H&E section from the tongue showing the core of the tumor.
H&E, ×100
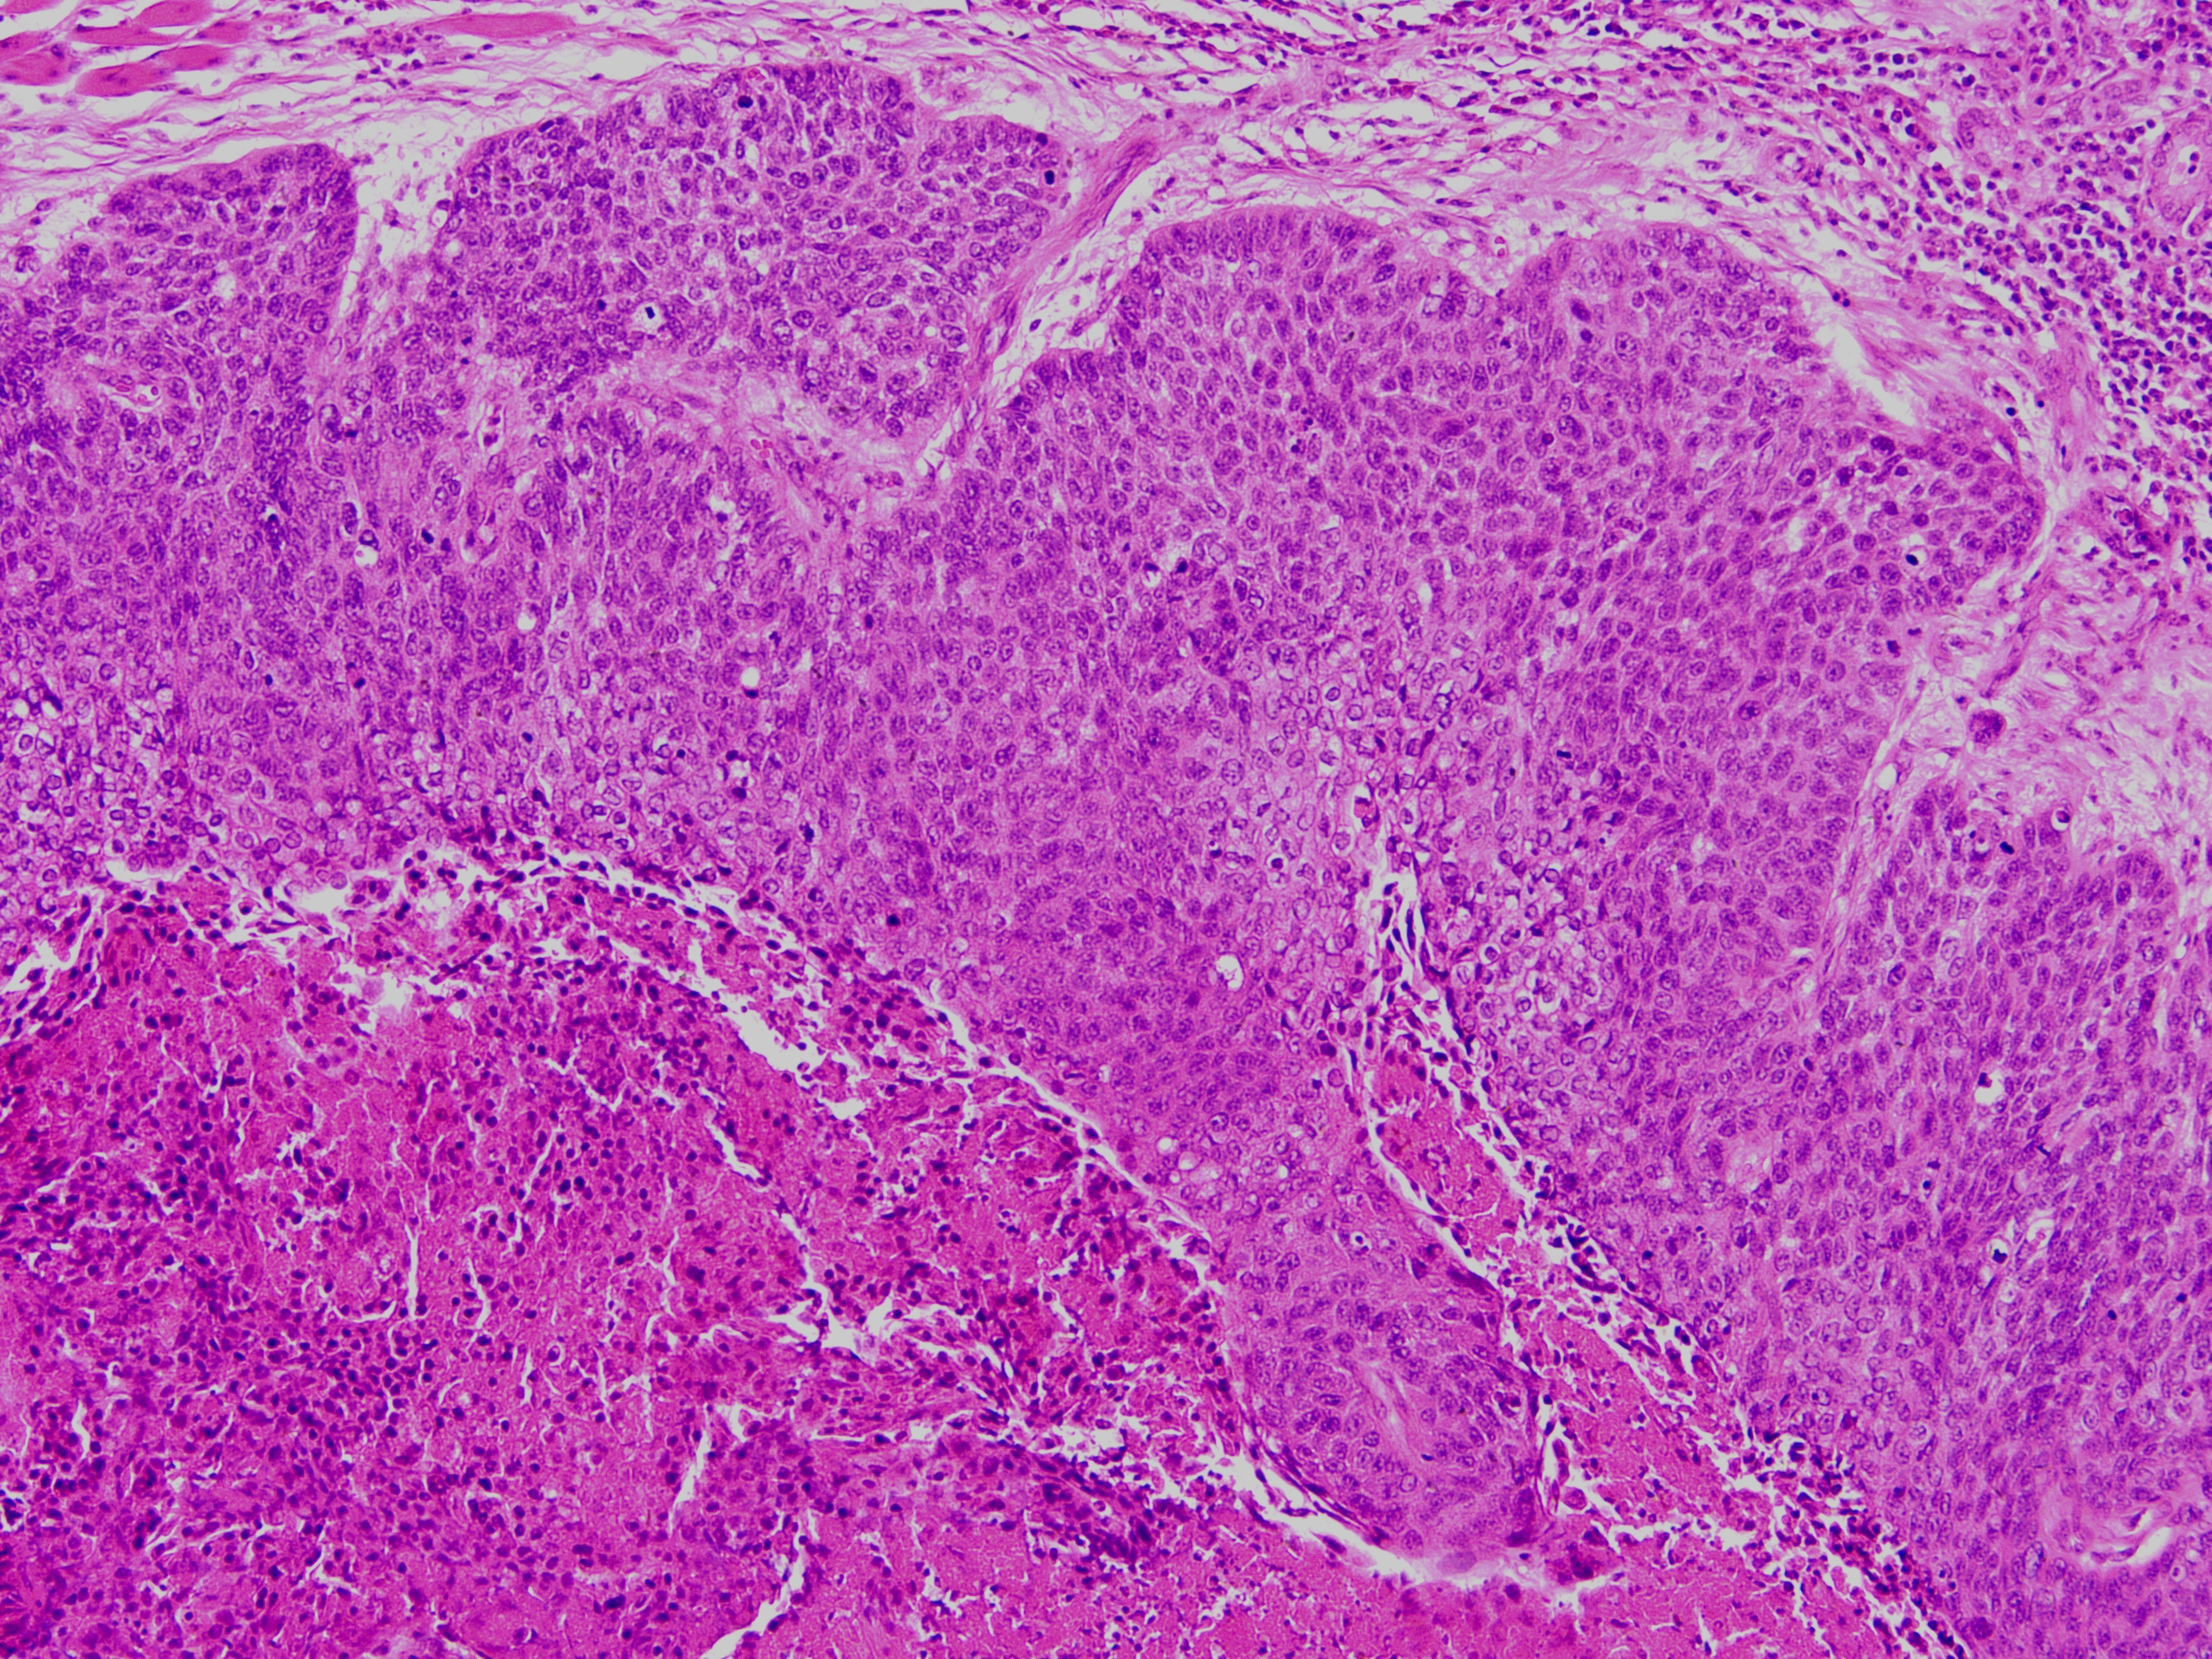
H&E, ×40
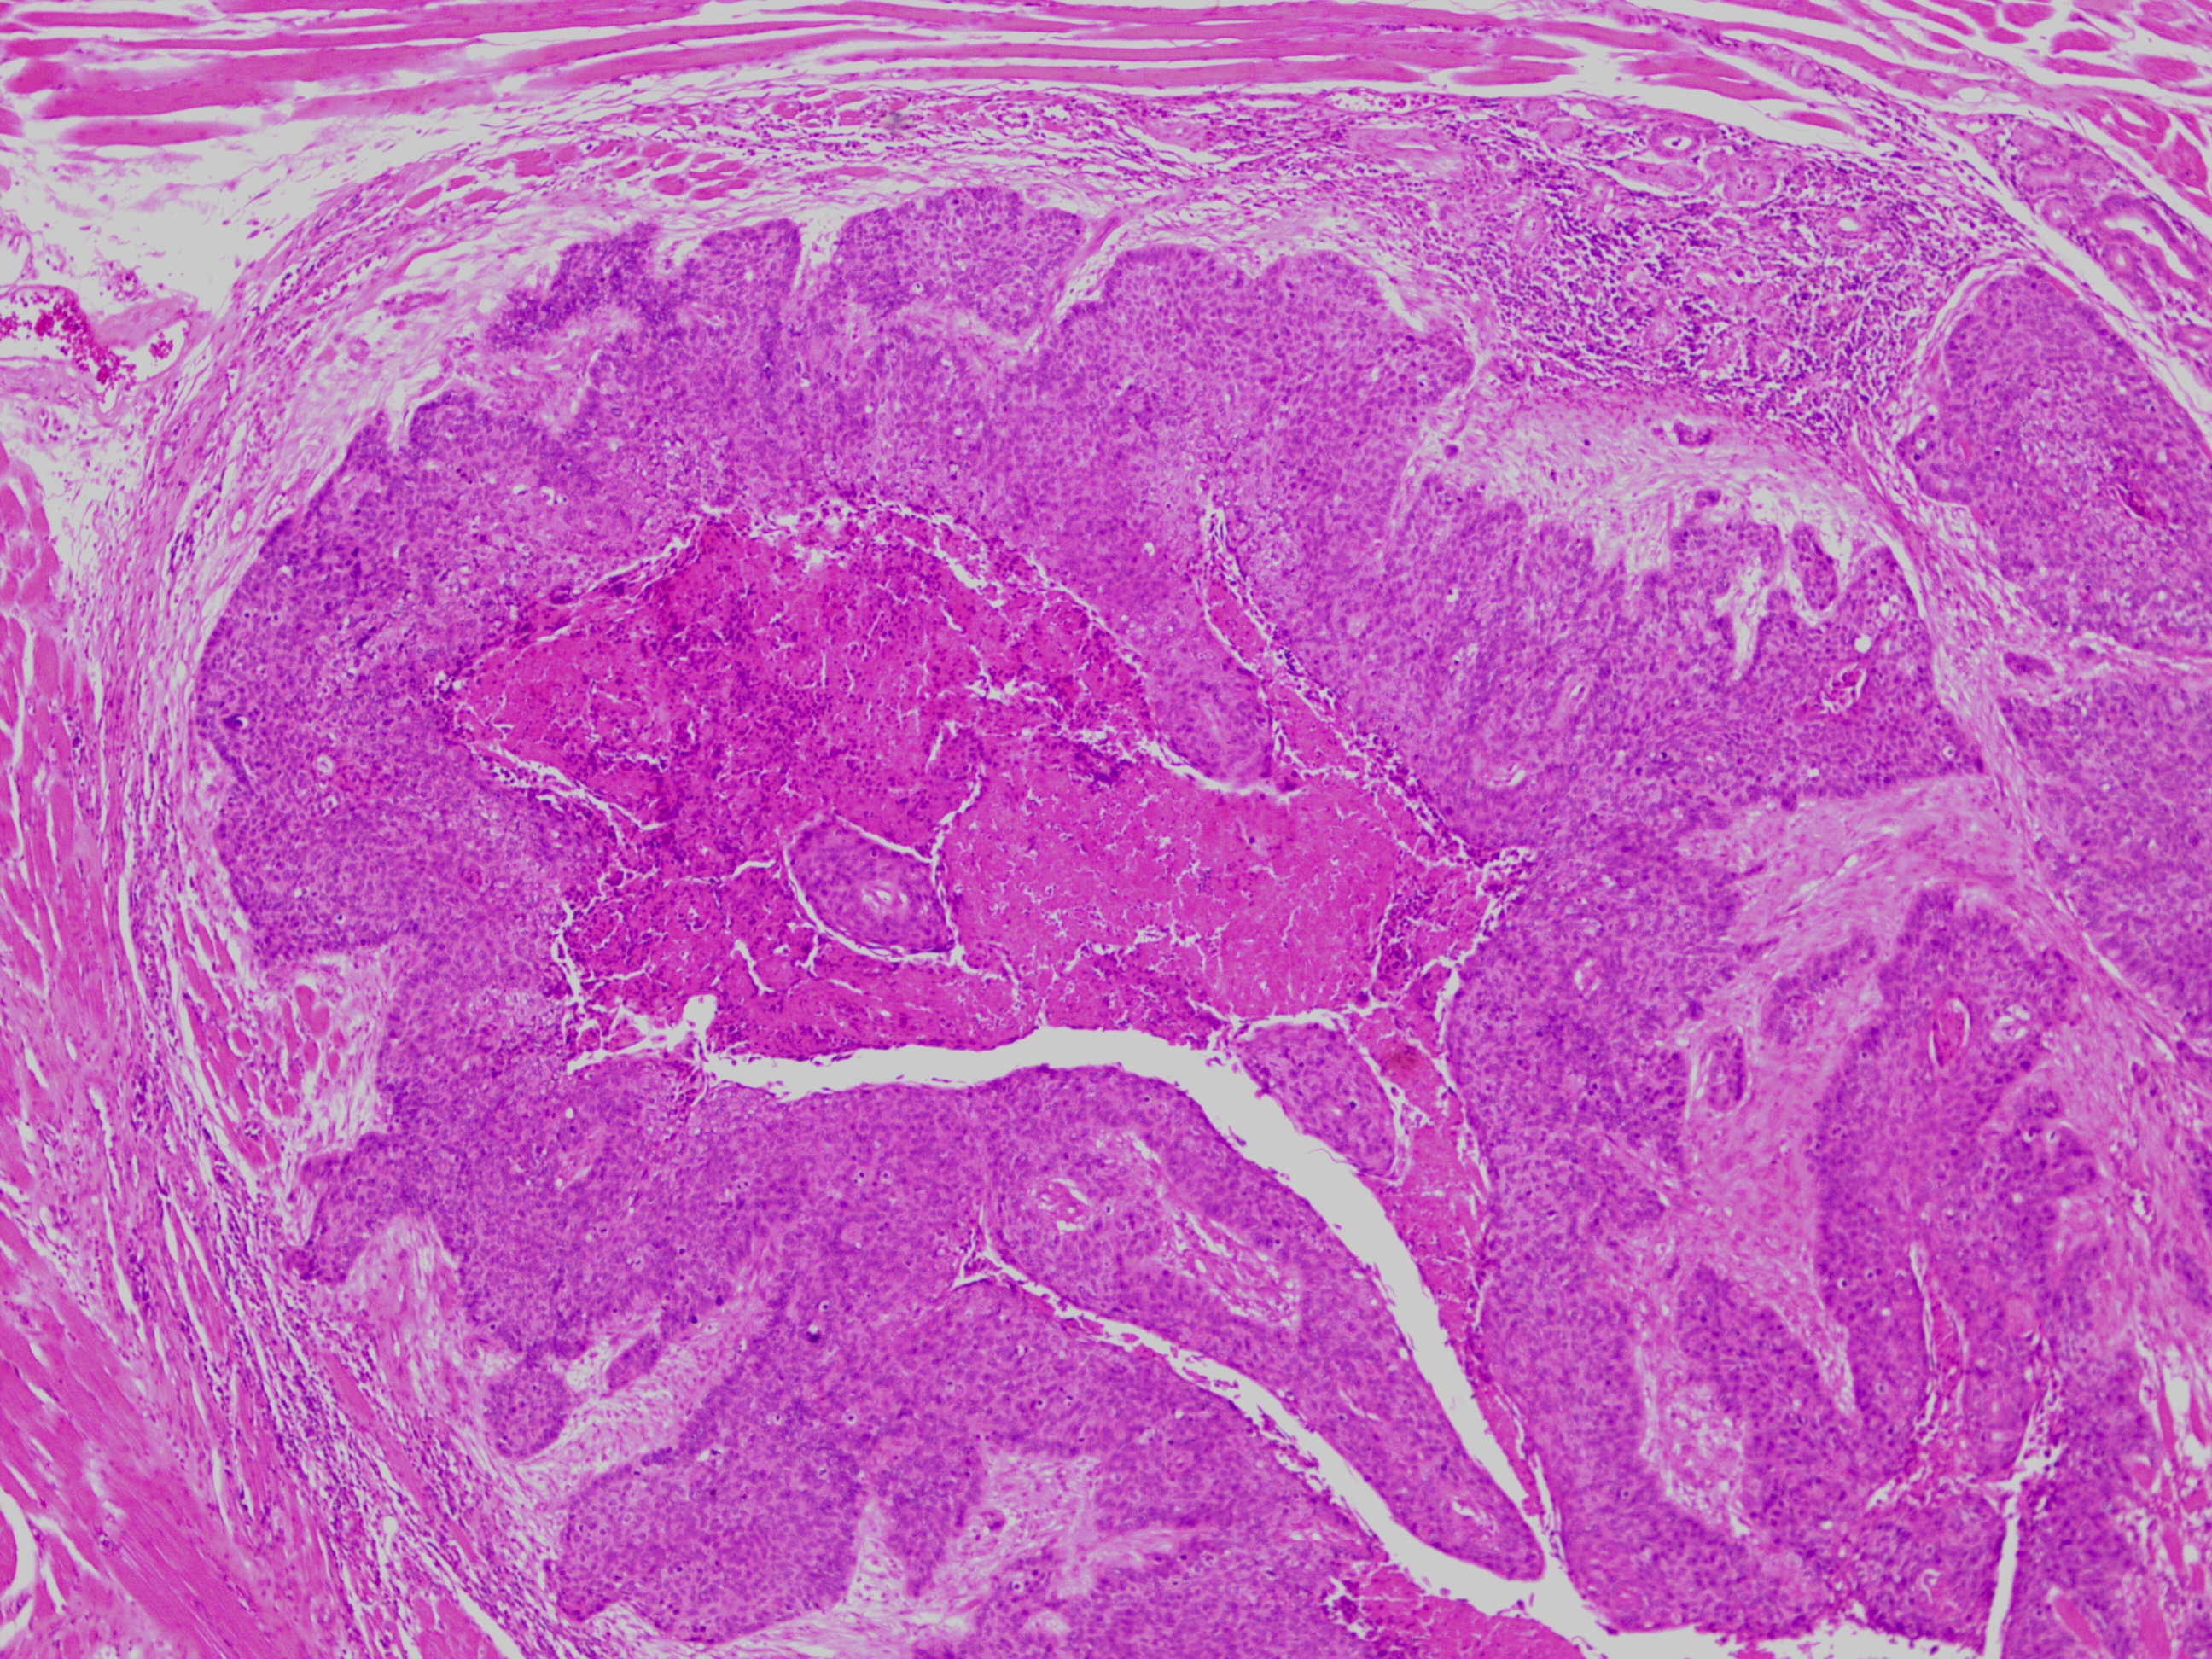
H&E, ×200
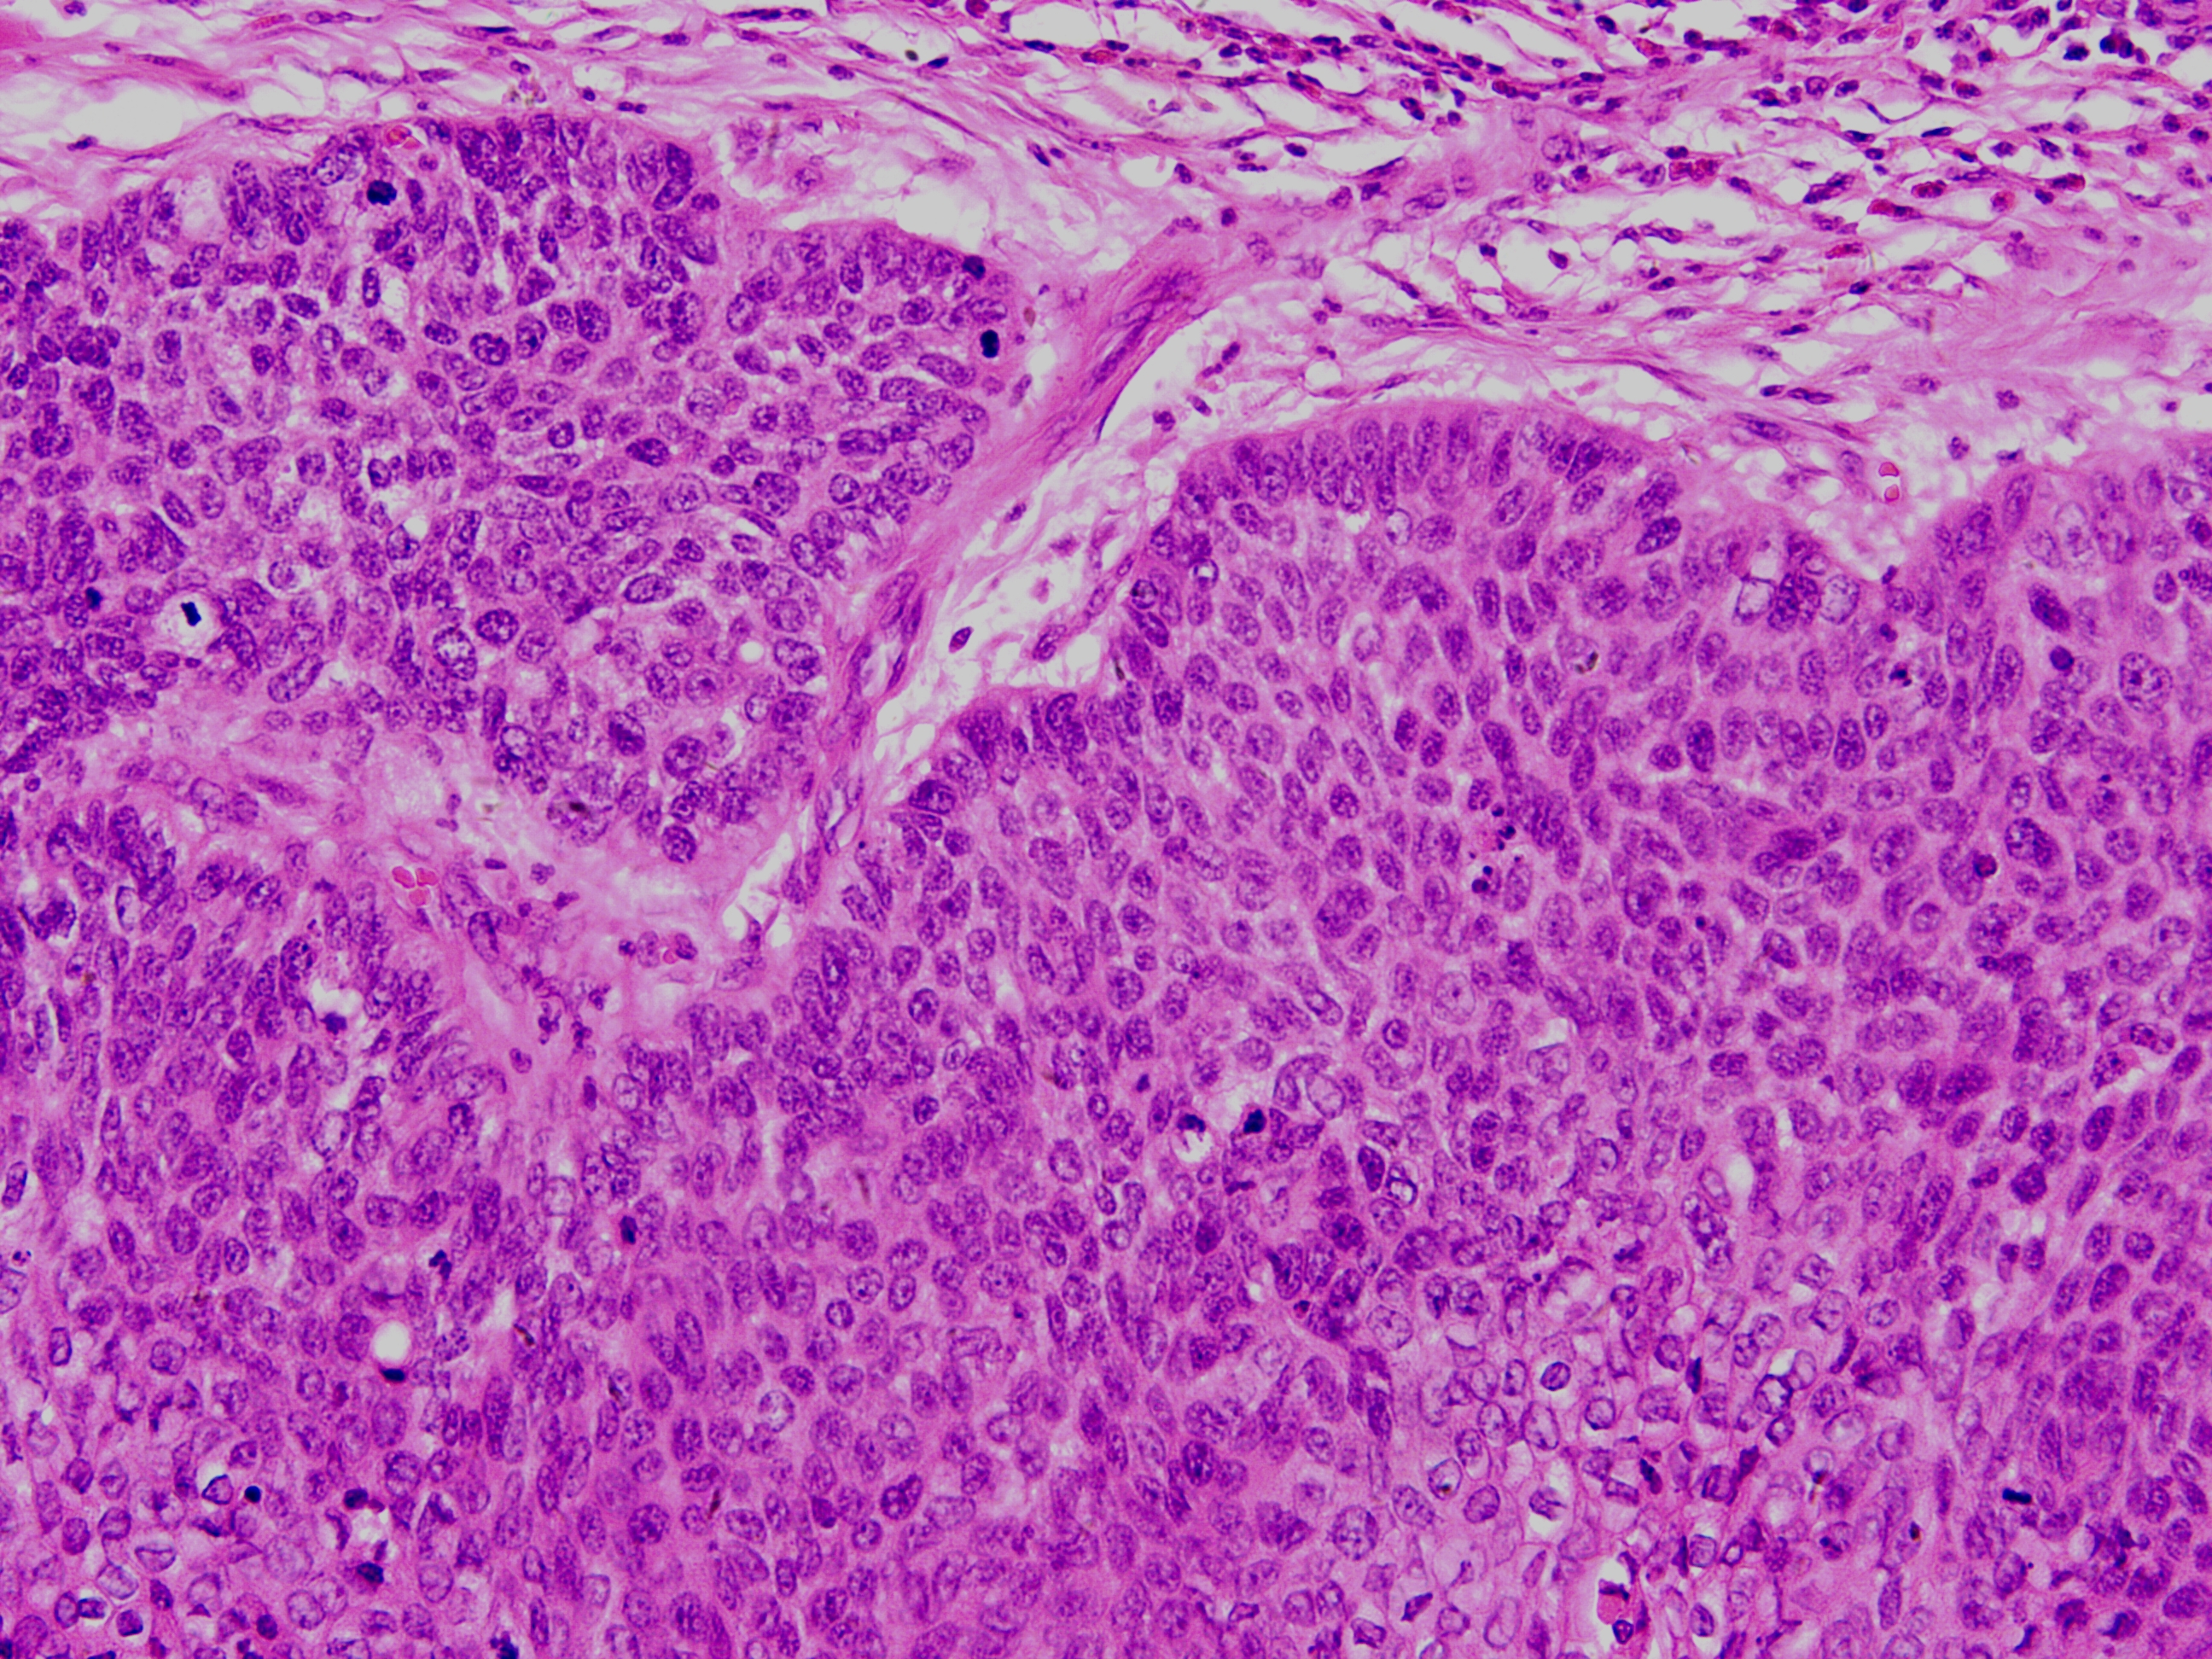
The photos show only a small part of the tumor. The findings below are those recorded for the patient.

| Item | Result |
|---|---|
| Diagnosis | squamous cell carcinoma |
| Histologic grade | moderately differentiated |
| Perineural invasion (PNI) | none recorded |
| Vascular invasion | none recorded |
| Regional lymph node metastasis | none recorded |
| Surgical margin | negative |